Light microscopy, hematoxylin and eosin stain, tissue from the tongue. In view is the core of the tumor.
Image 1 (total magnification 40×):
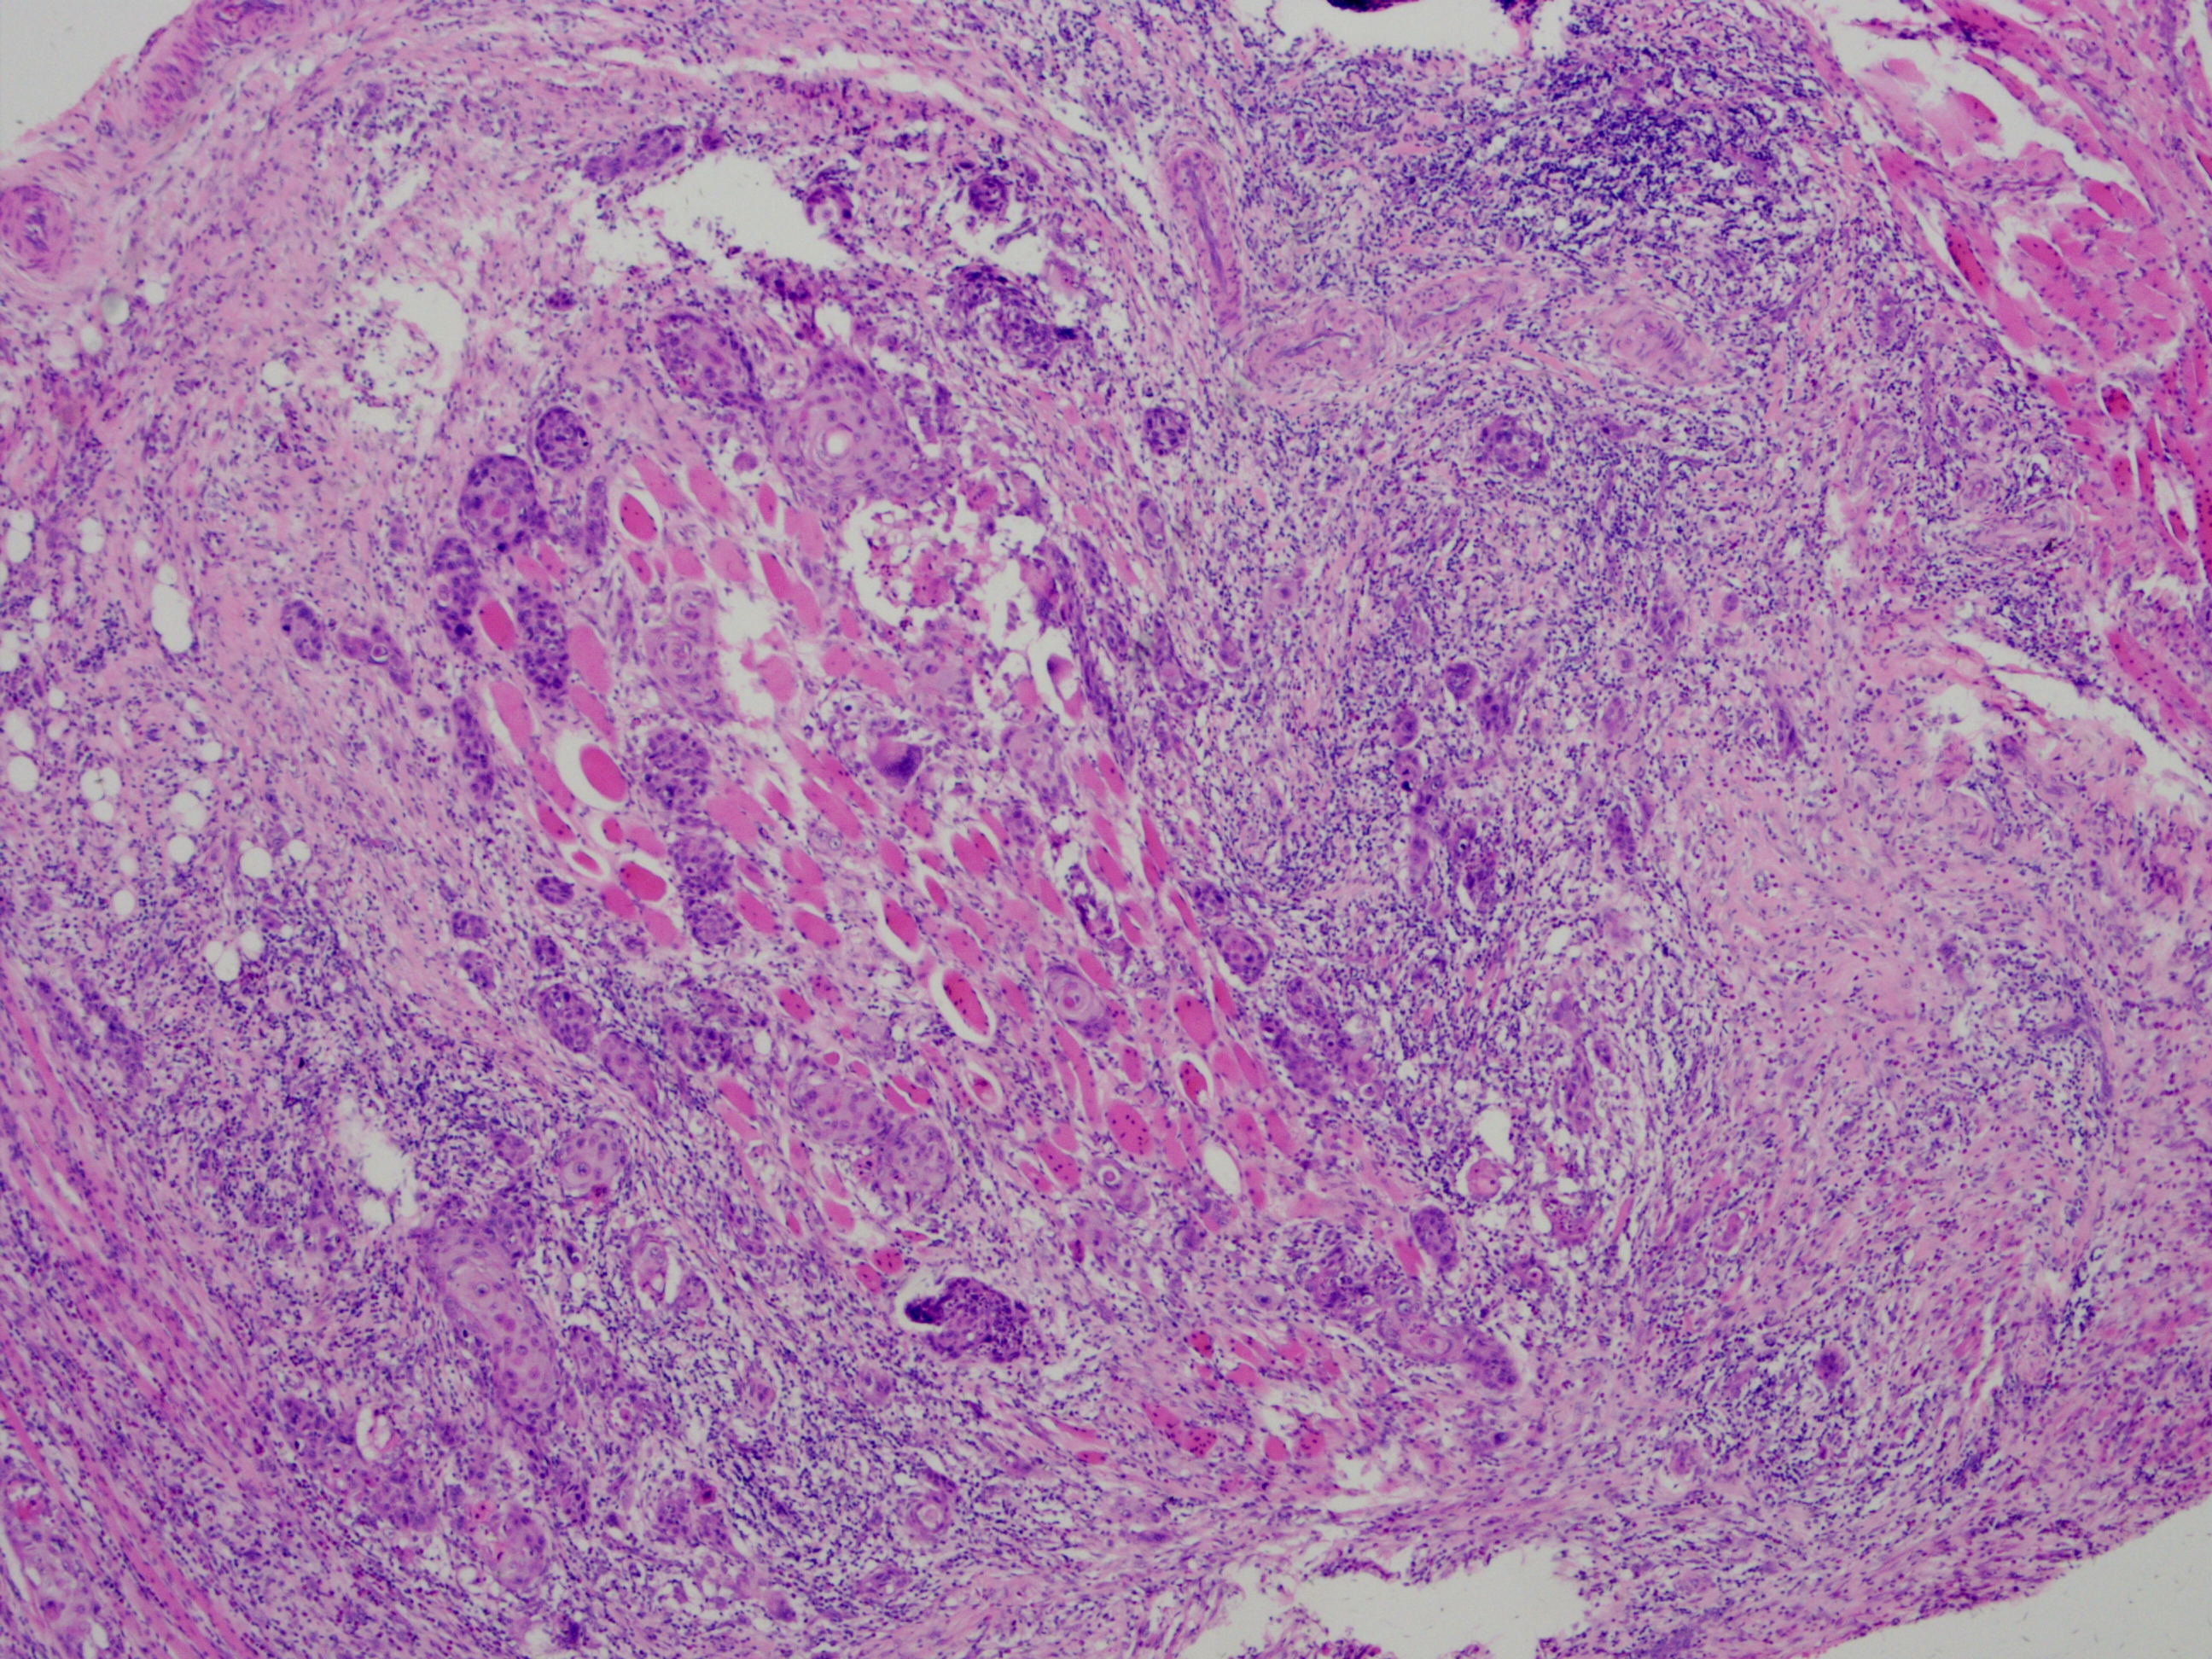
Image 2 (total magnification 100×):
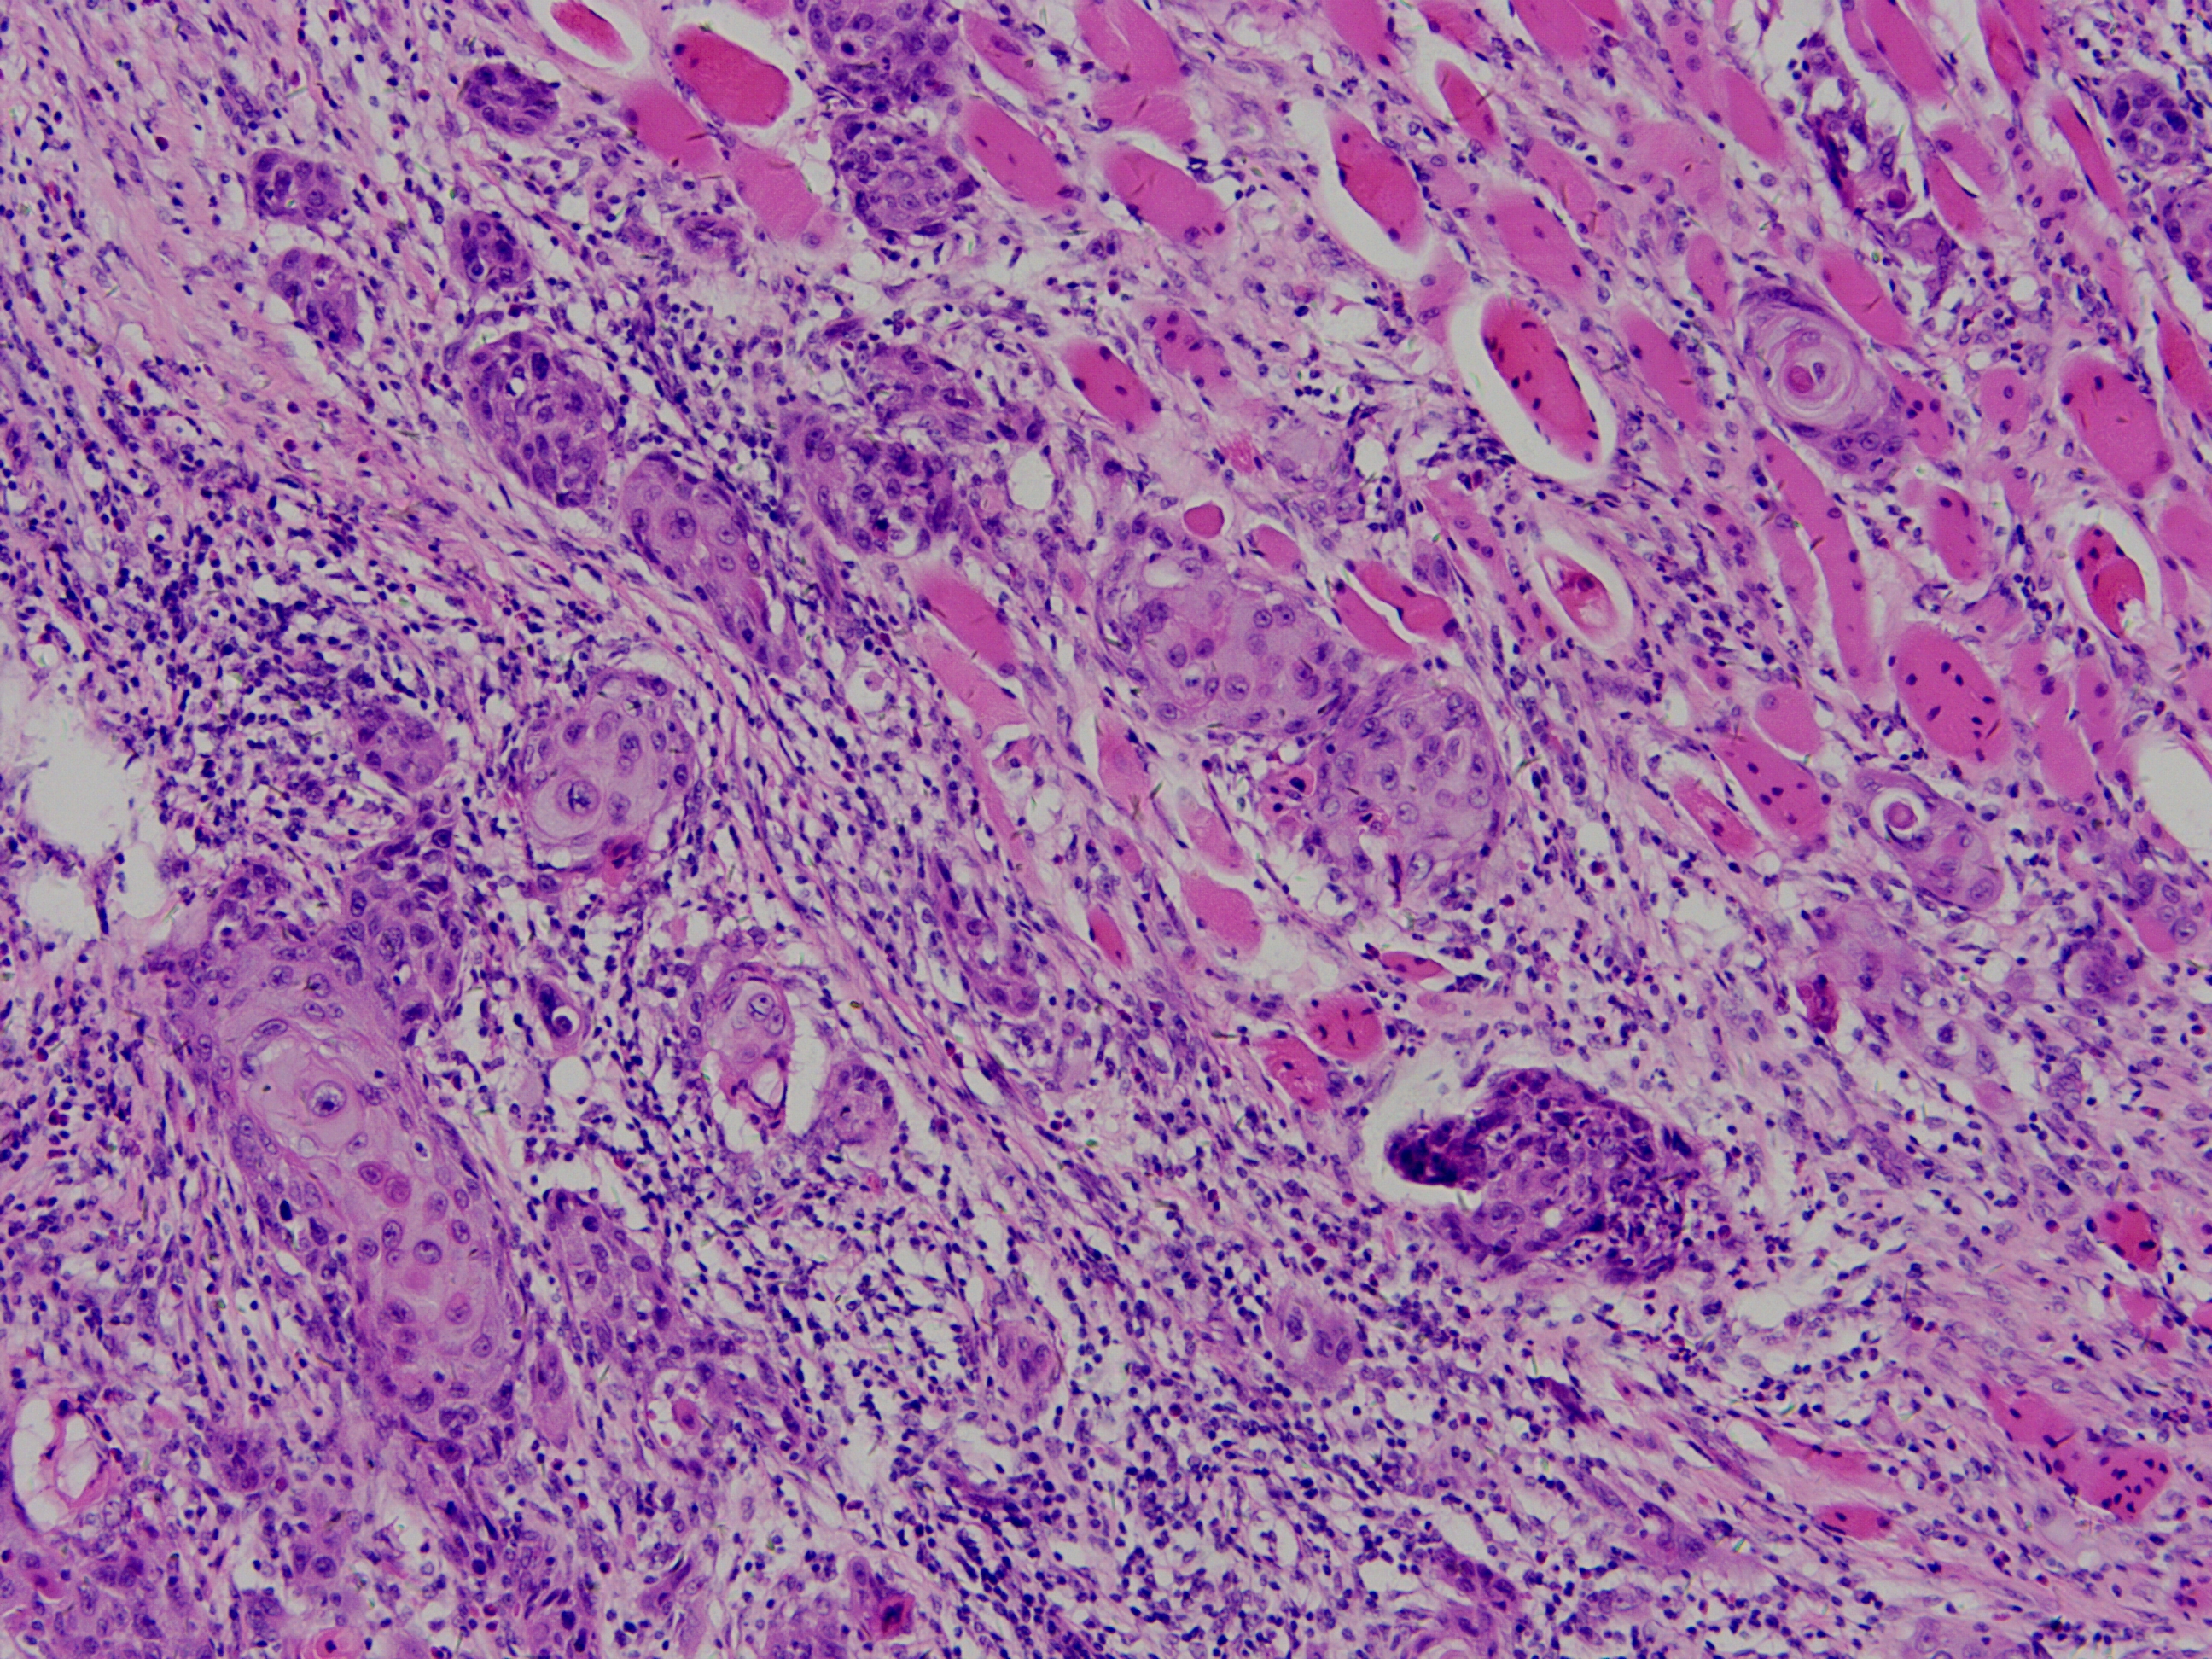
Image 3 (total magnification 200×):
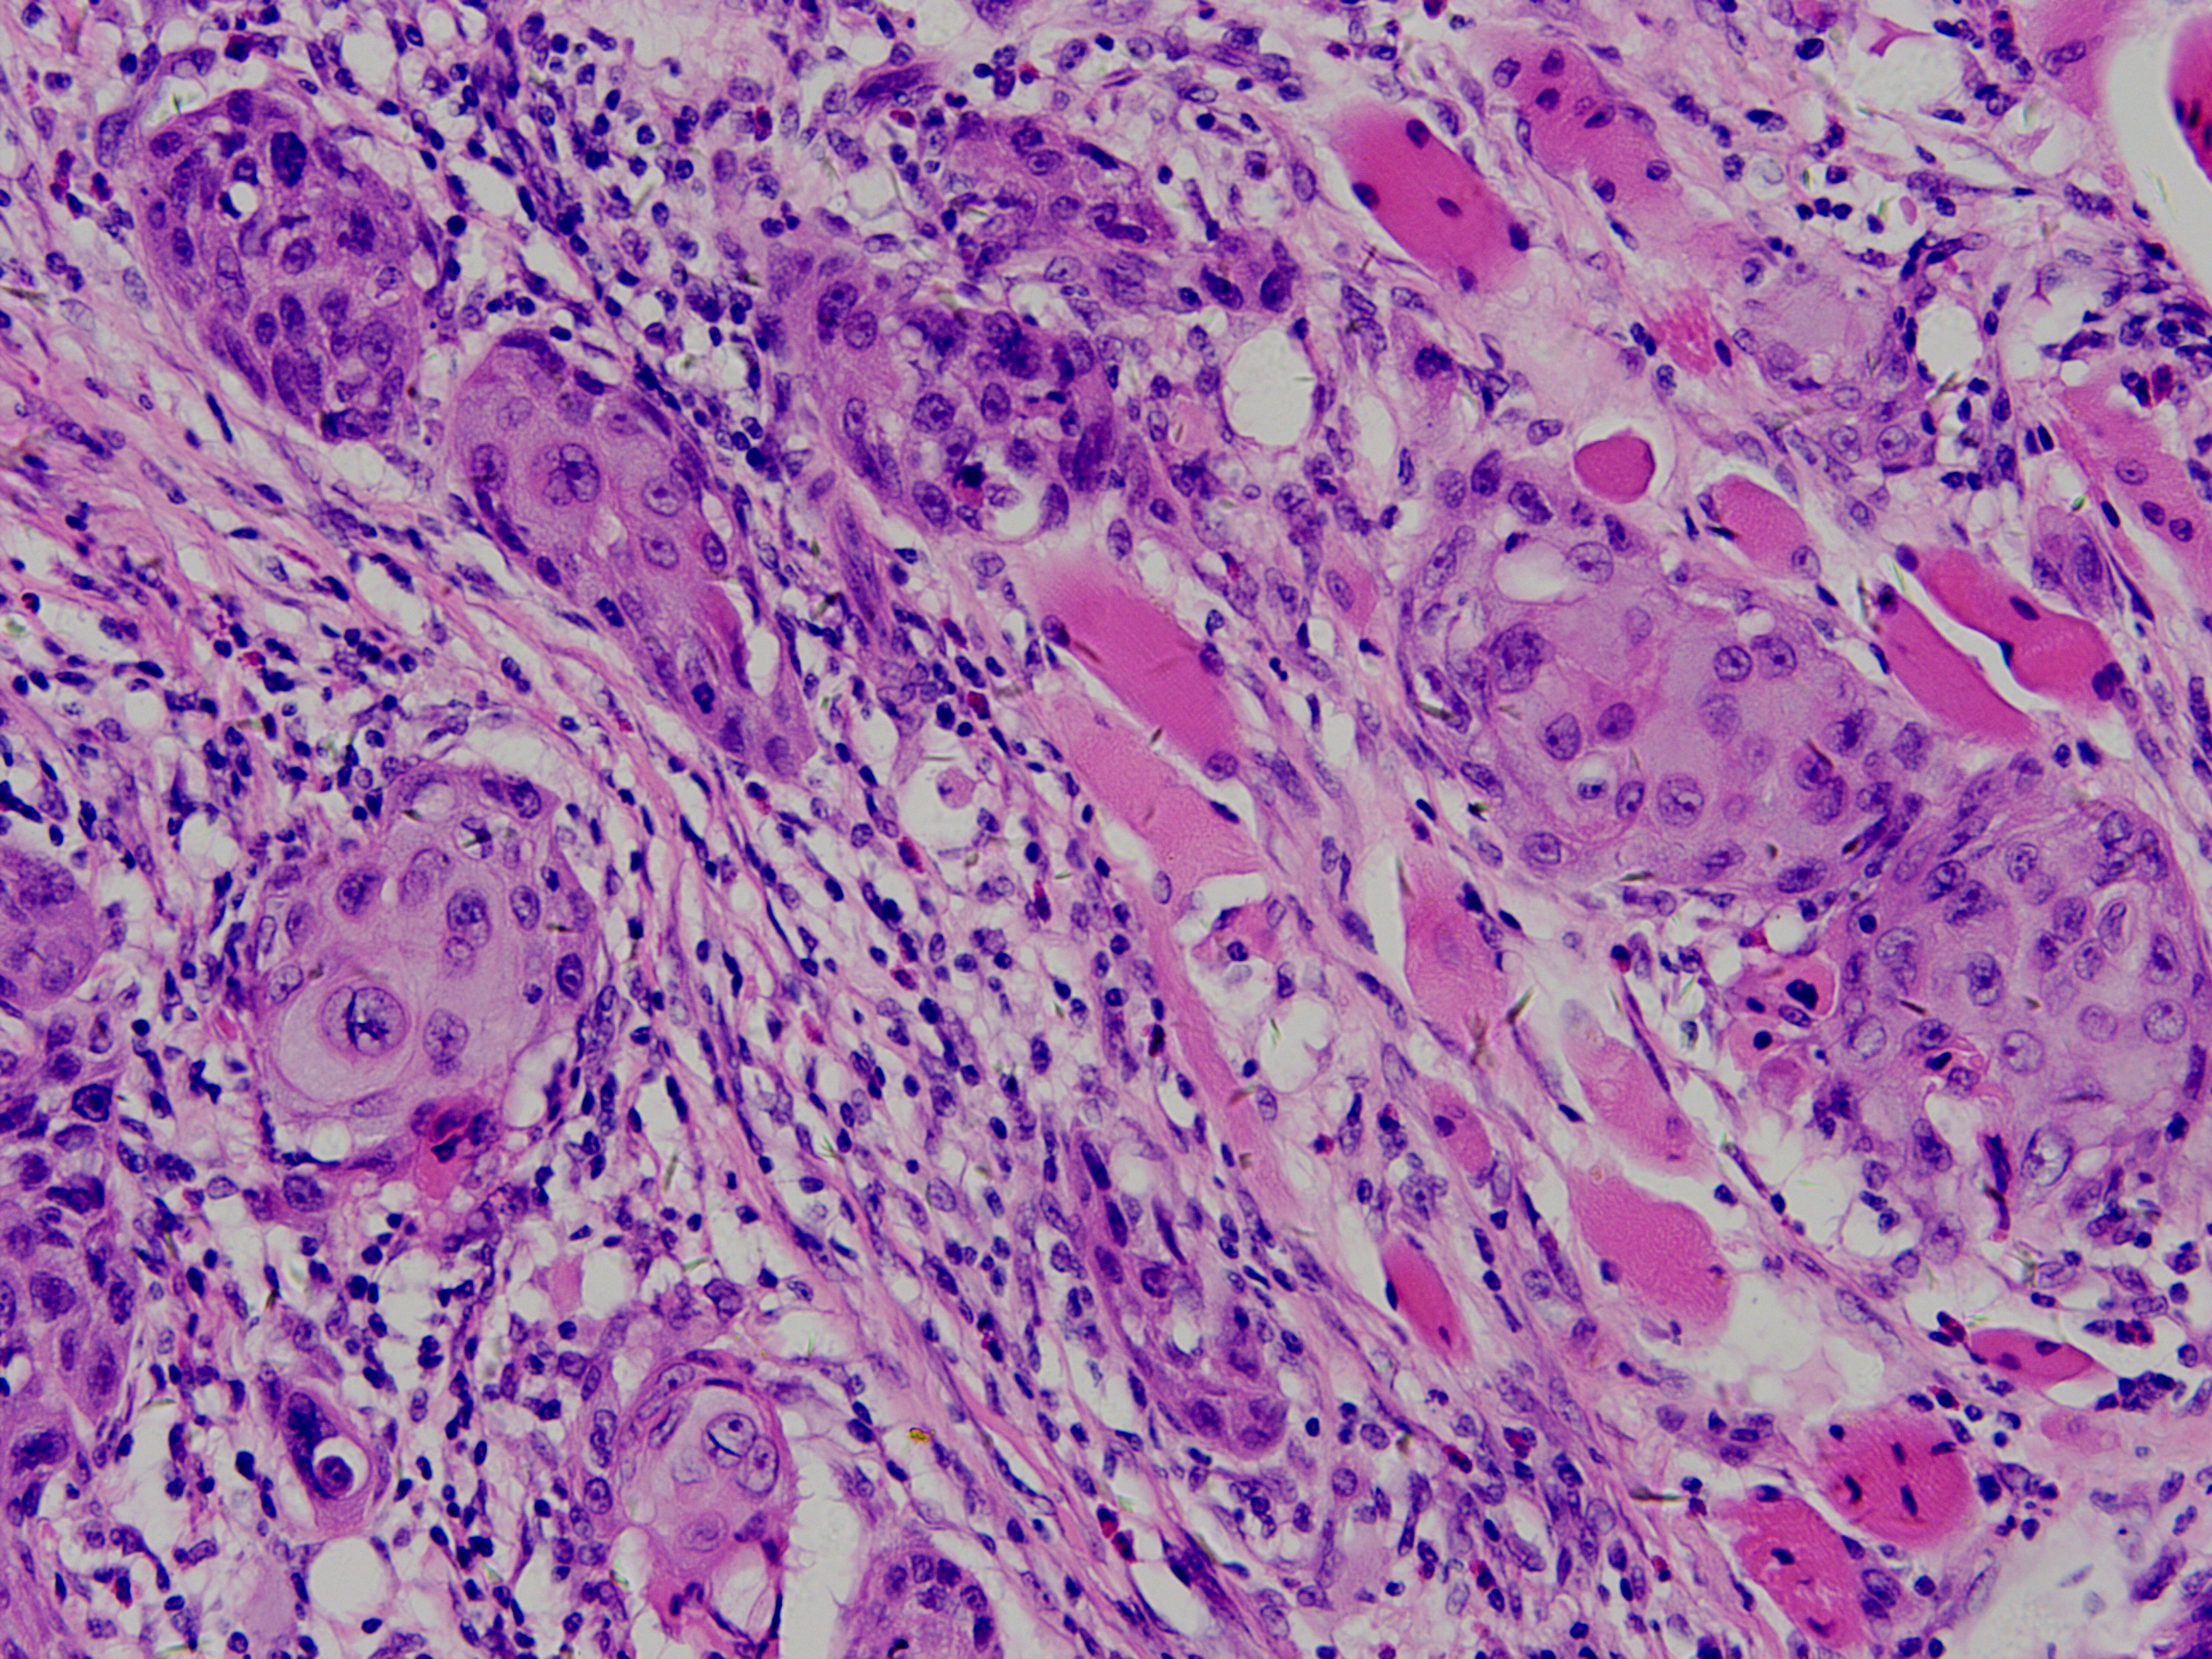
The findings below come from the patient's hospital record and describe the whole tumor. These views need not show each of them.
Diagnosis: squamous cell carcinoma
Differentiation: moderately differentiated
Vascular invasion: not recorded
Perineural invasion (PNI): present
Lymph node metastasis: not recorded
Resection margin: negative